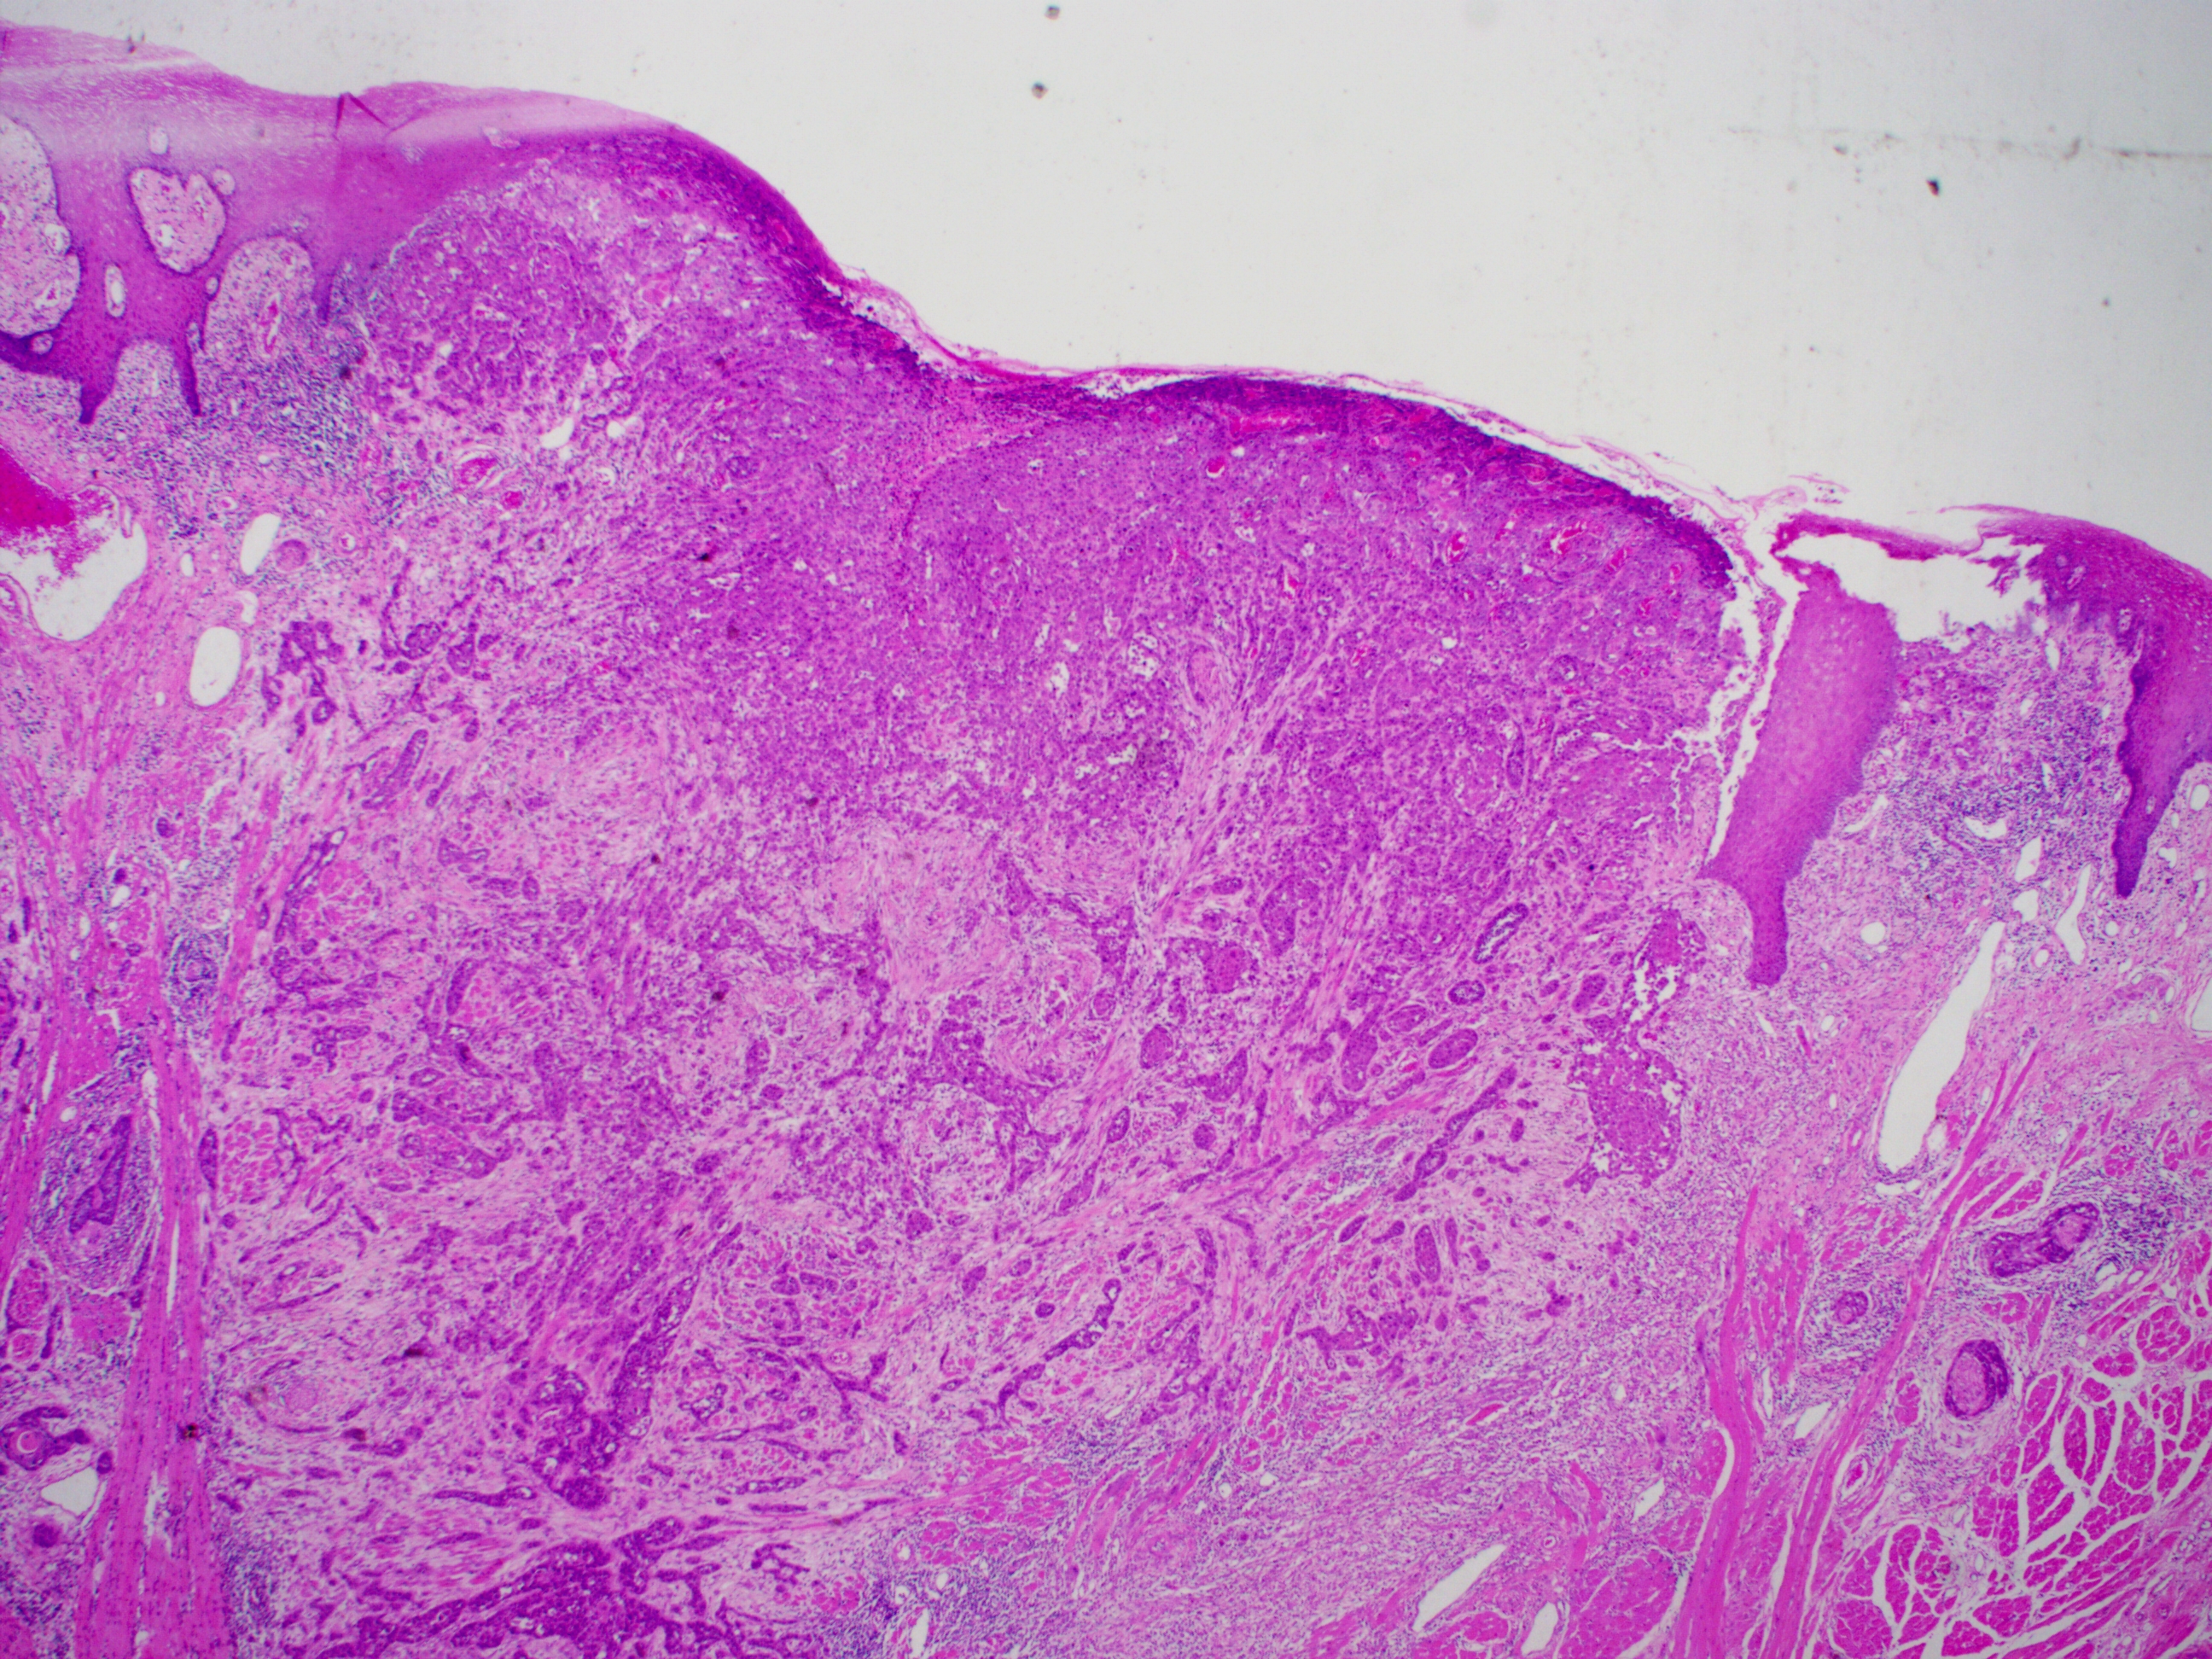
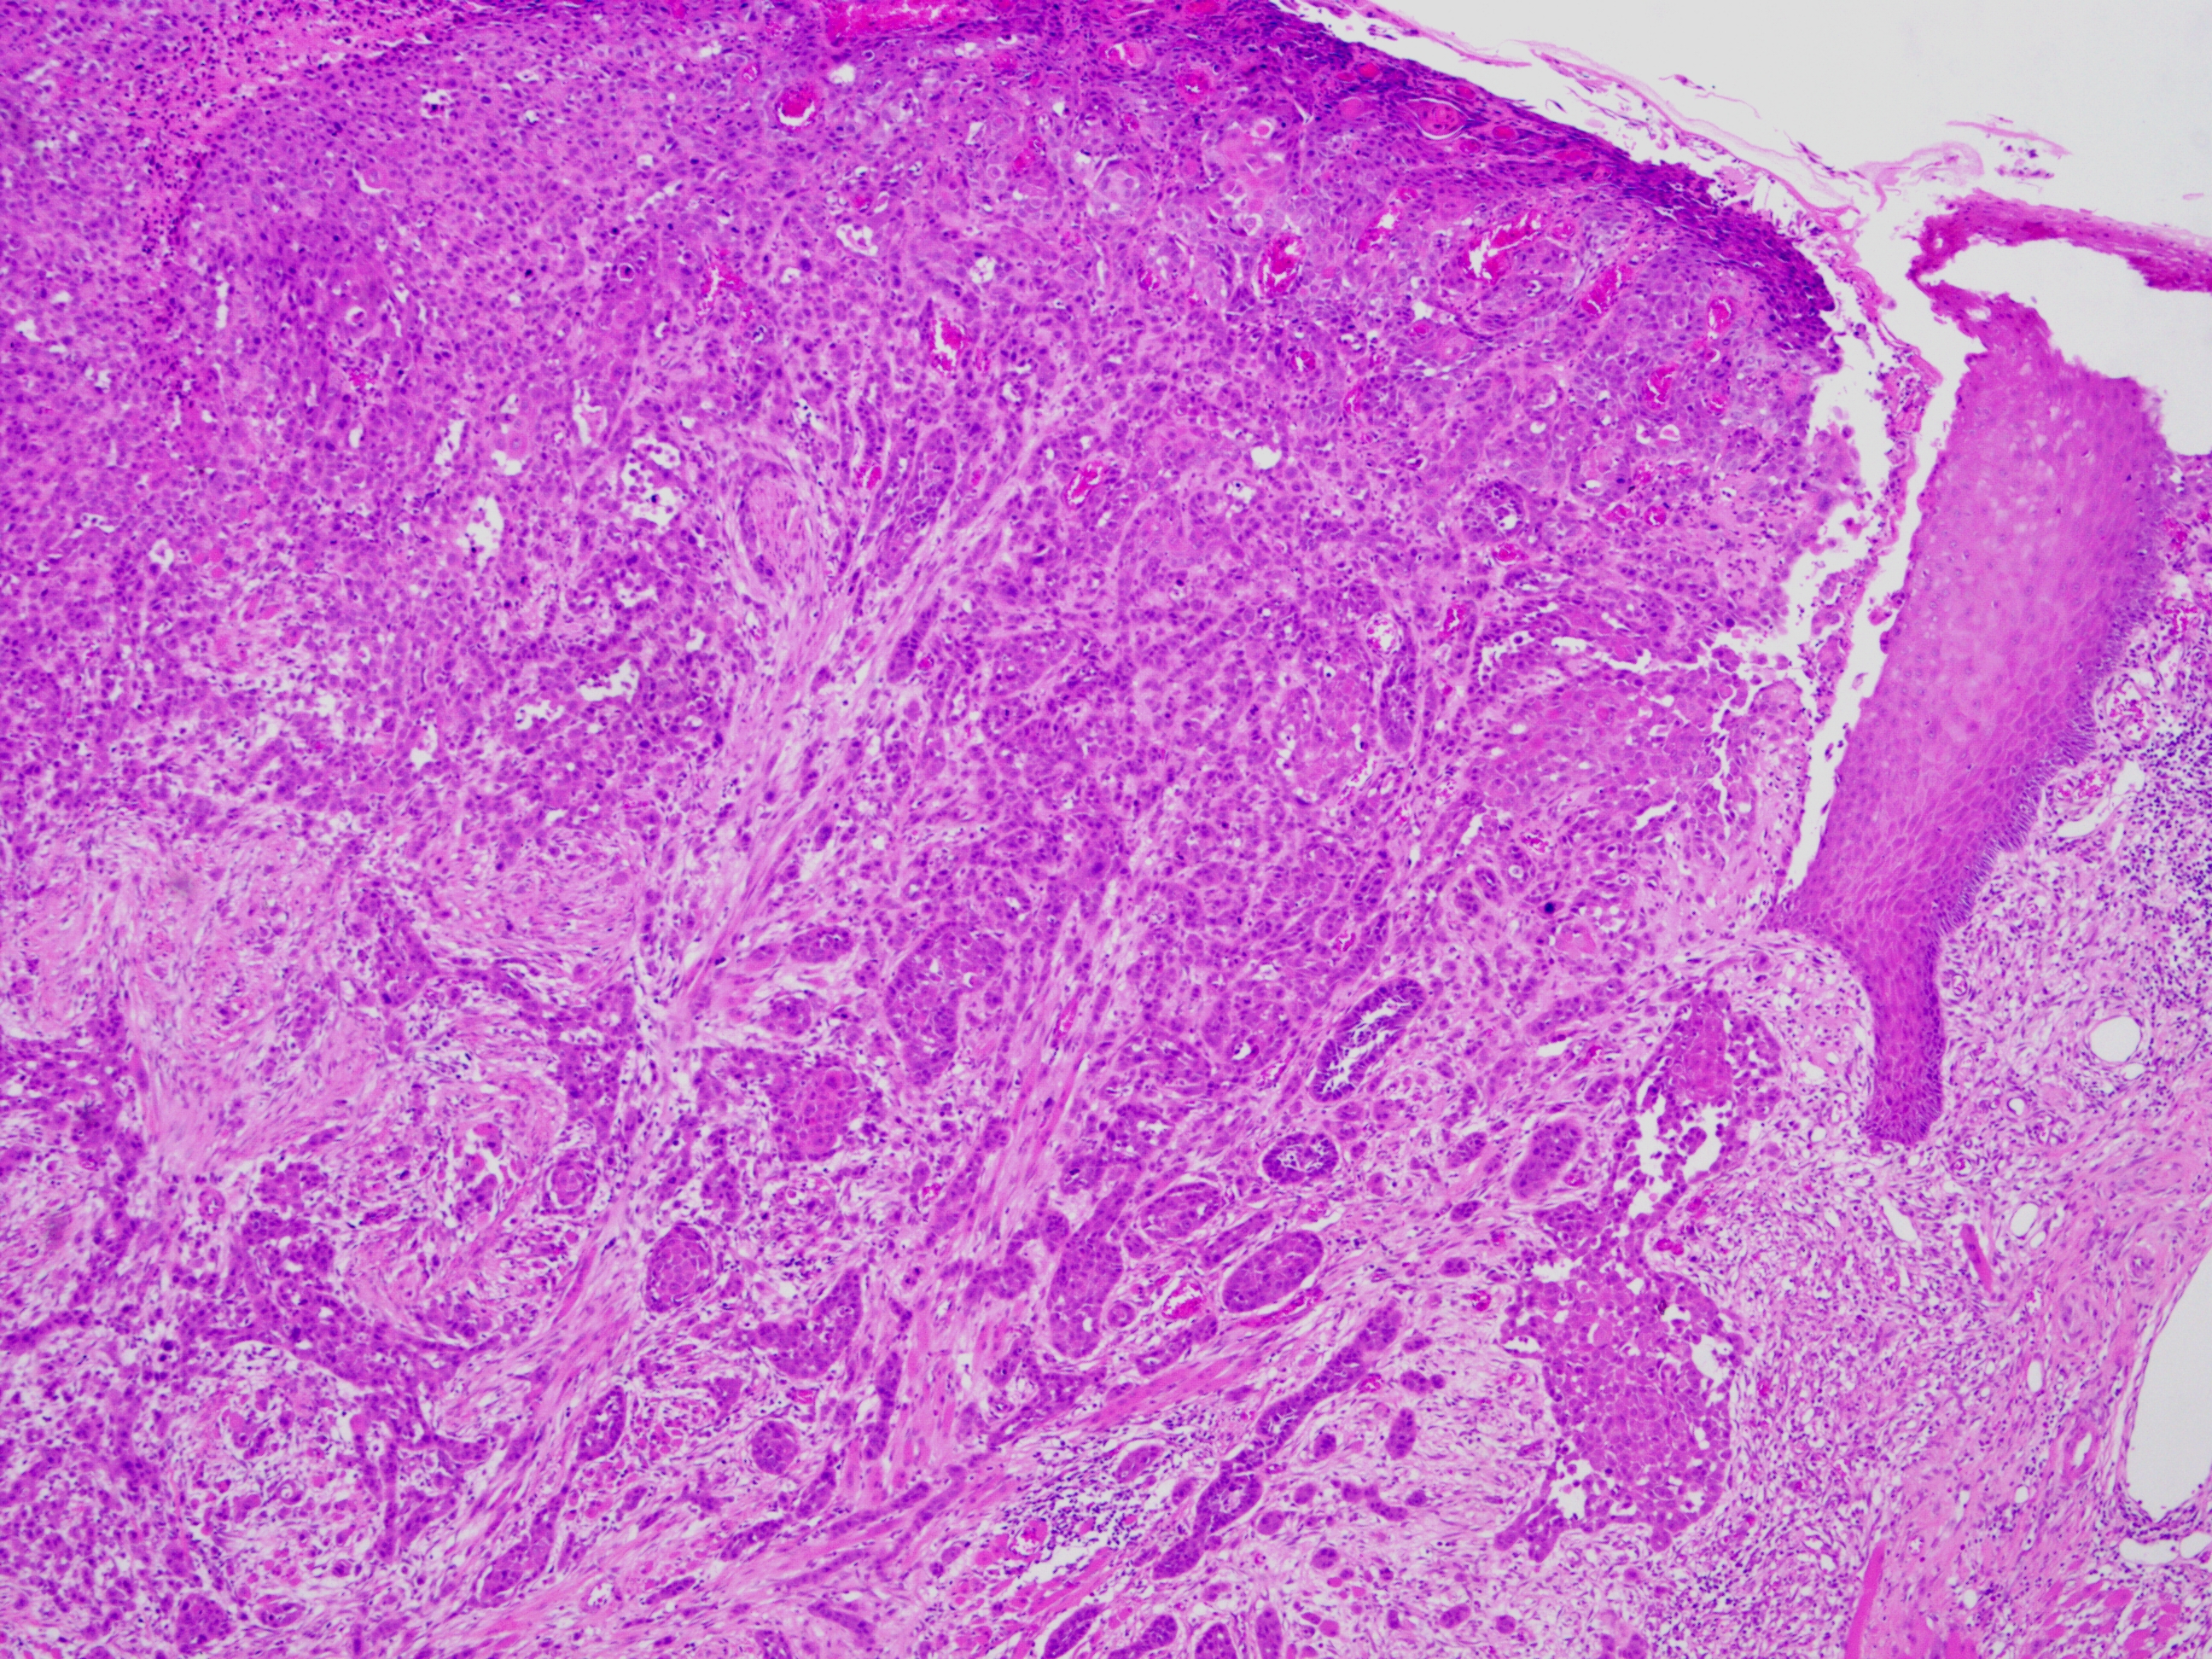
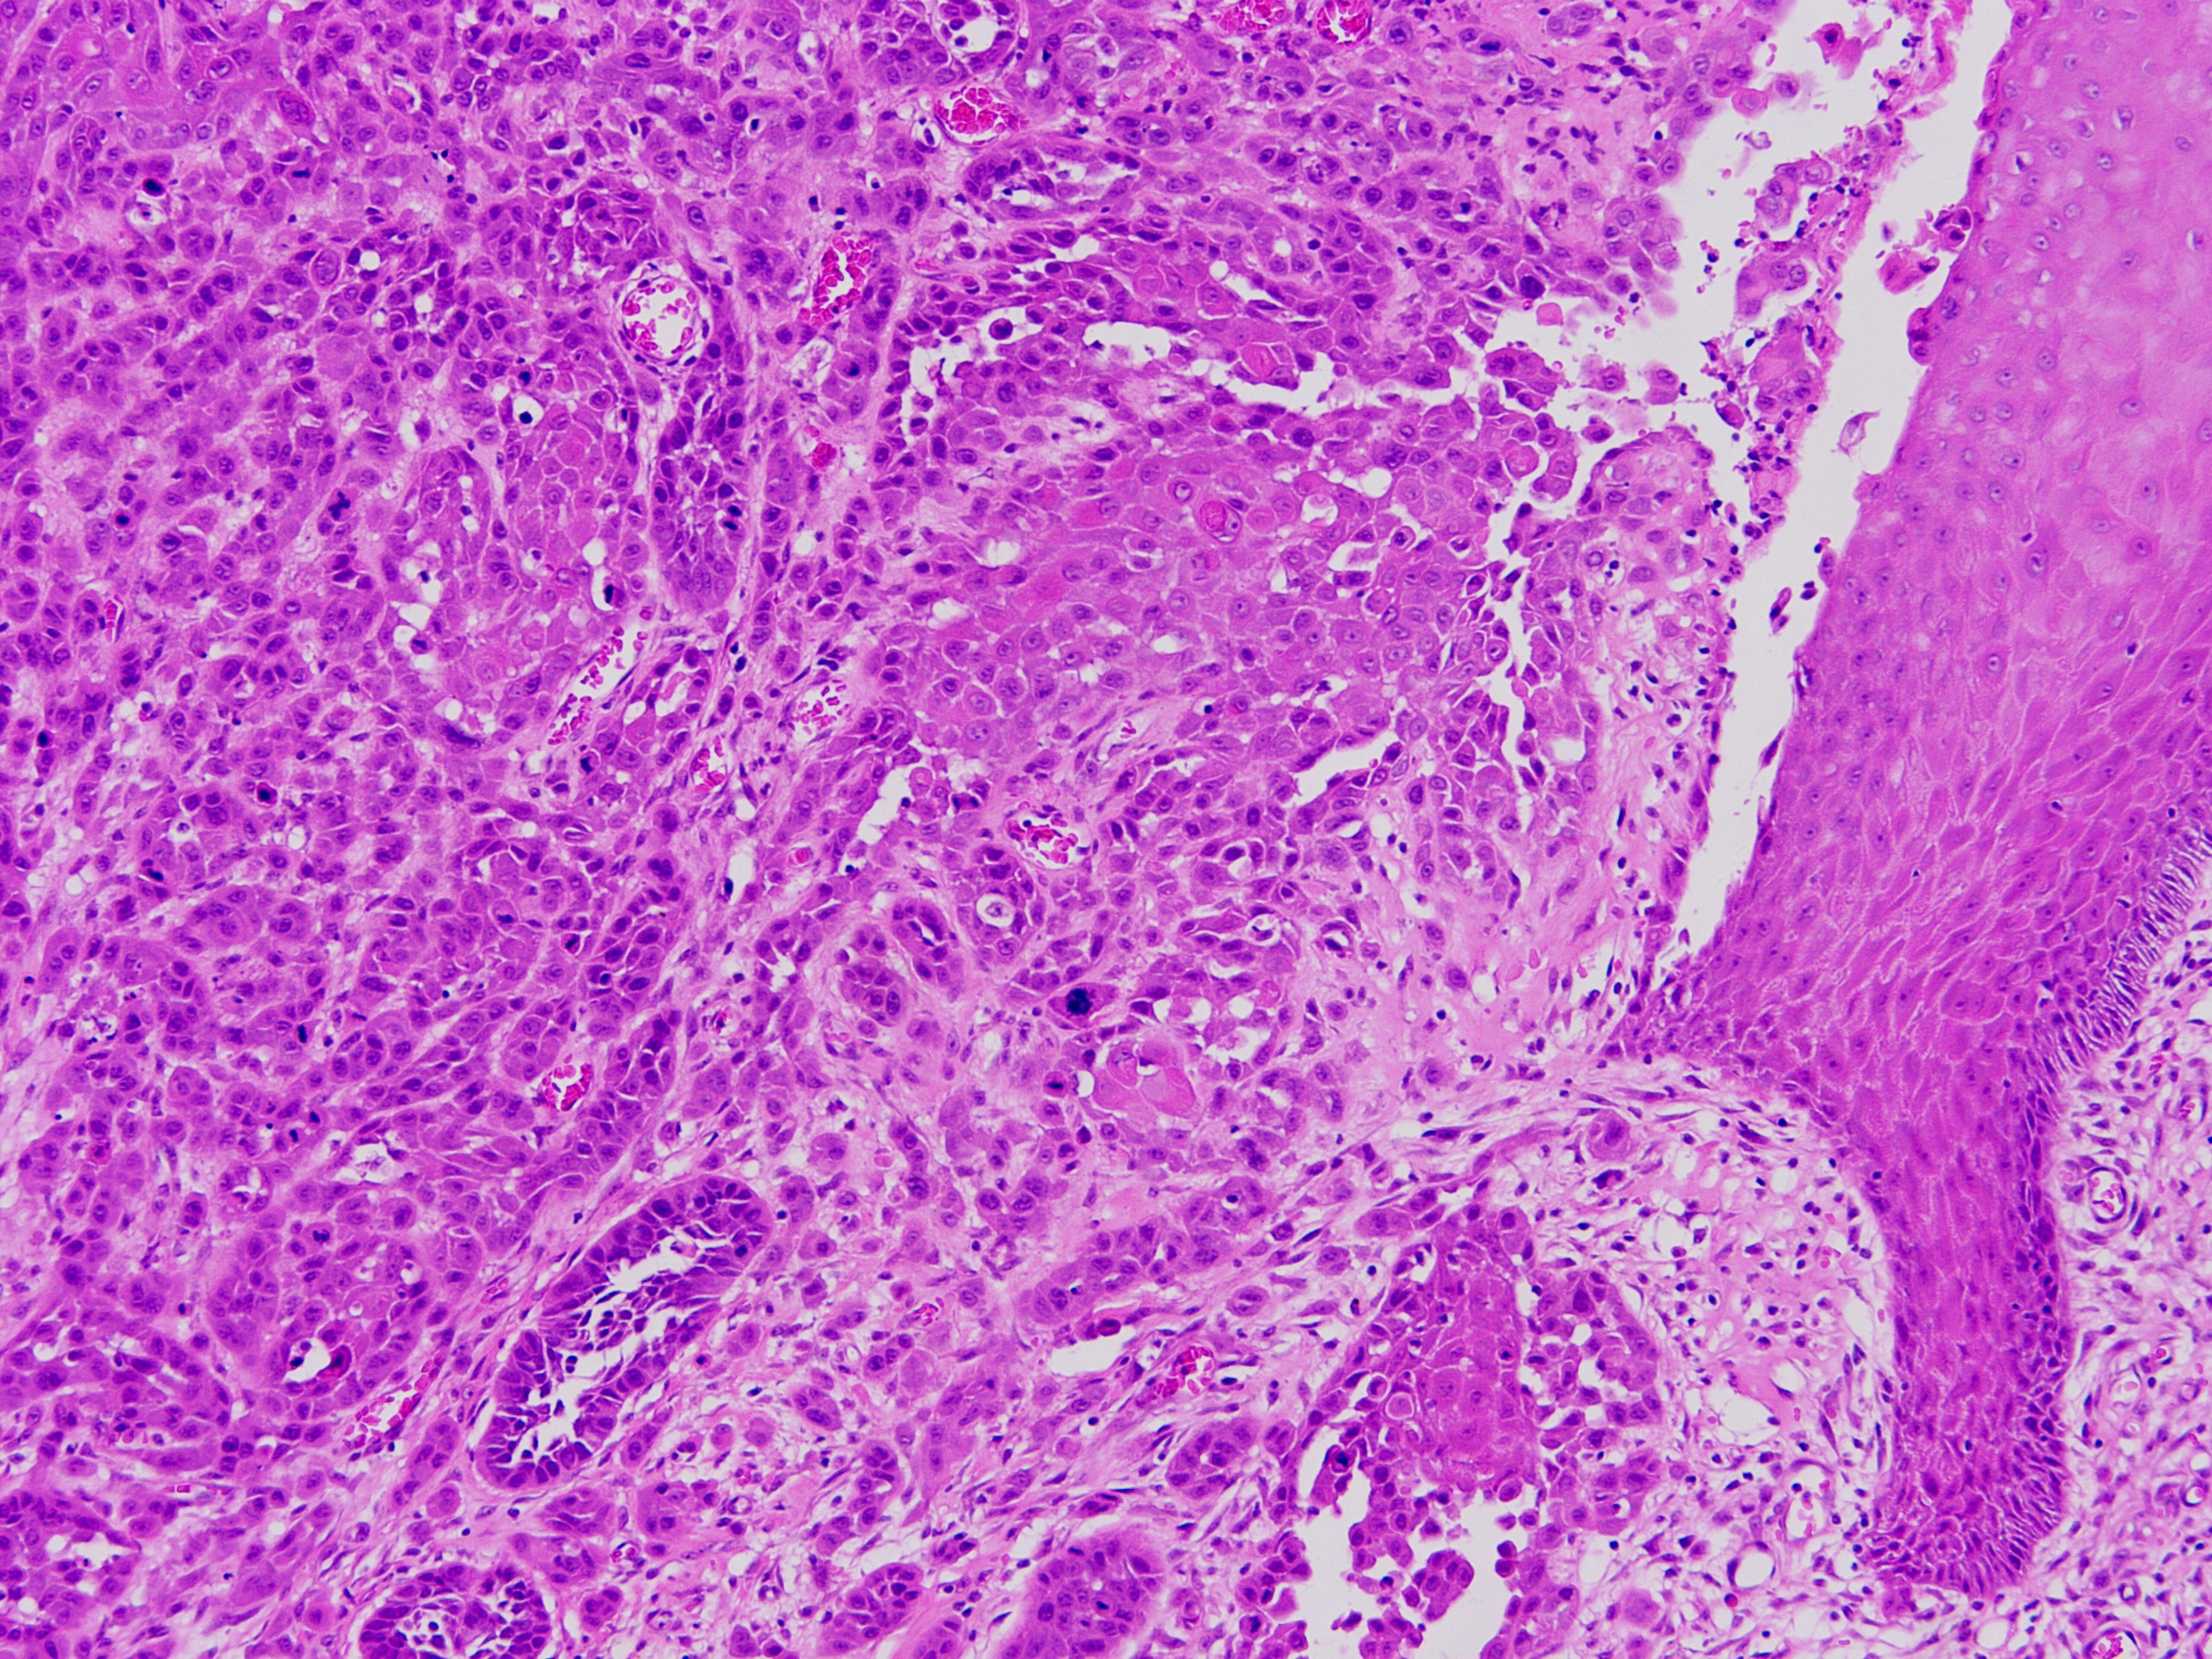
Formalin-fixed, paraffin-embedded tissue from the tongue, stained with H&E; three views of one area from the tumor at ×20, ×40 and ×100, in that order.
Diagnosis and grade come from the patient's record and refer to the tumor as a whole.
The tumor was diagnosed as oral squamous cell carcinoma, poorly differentiated.